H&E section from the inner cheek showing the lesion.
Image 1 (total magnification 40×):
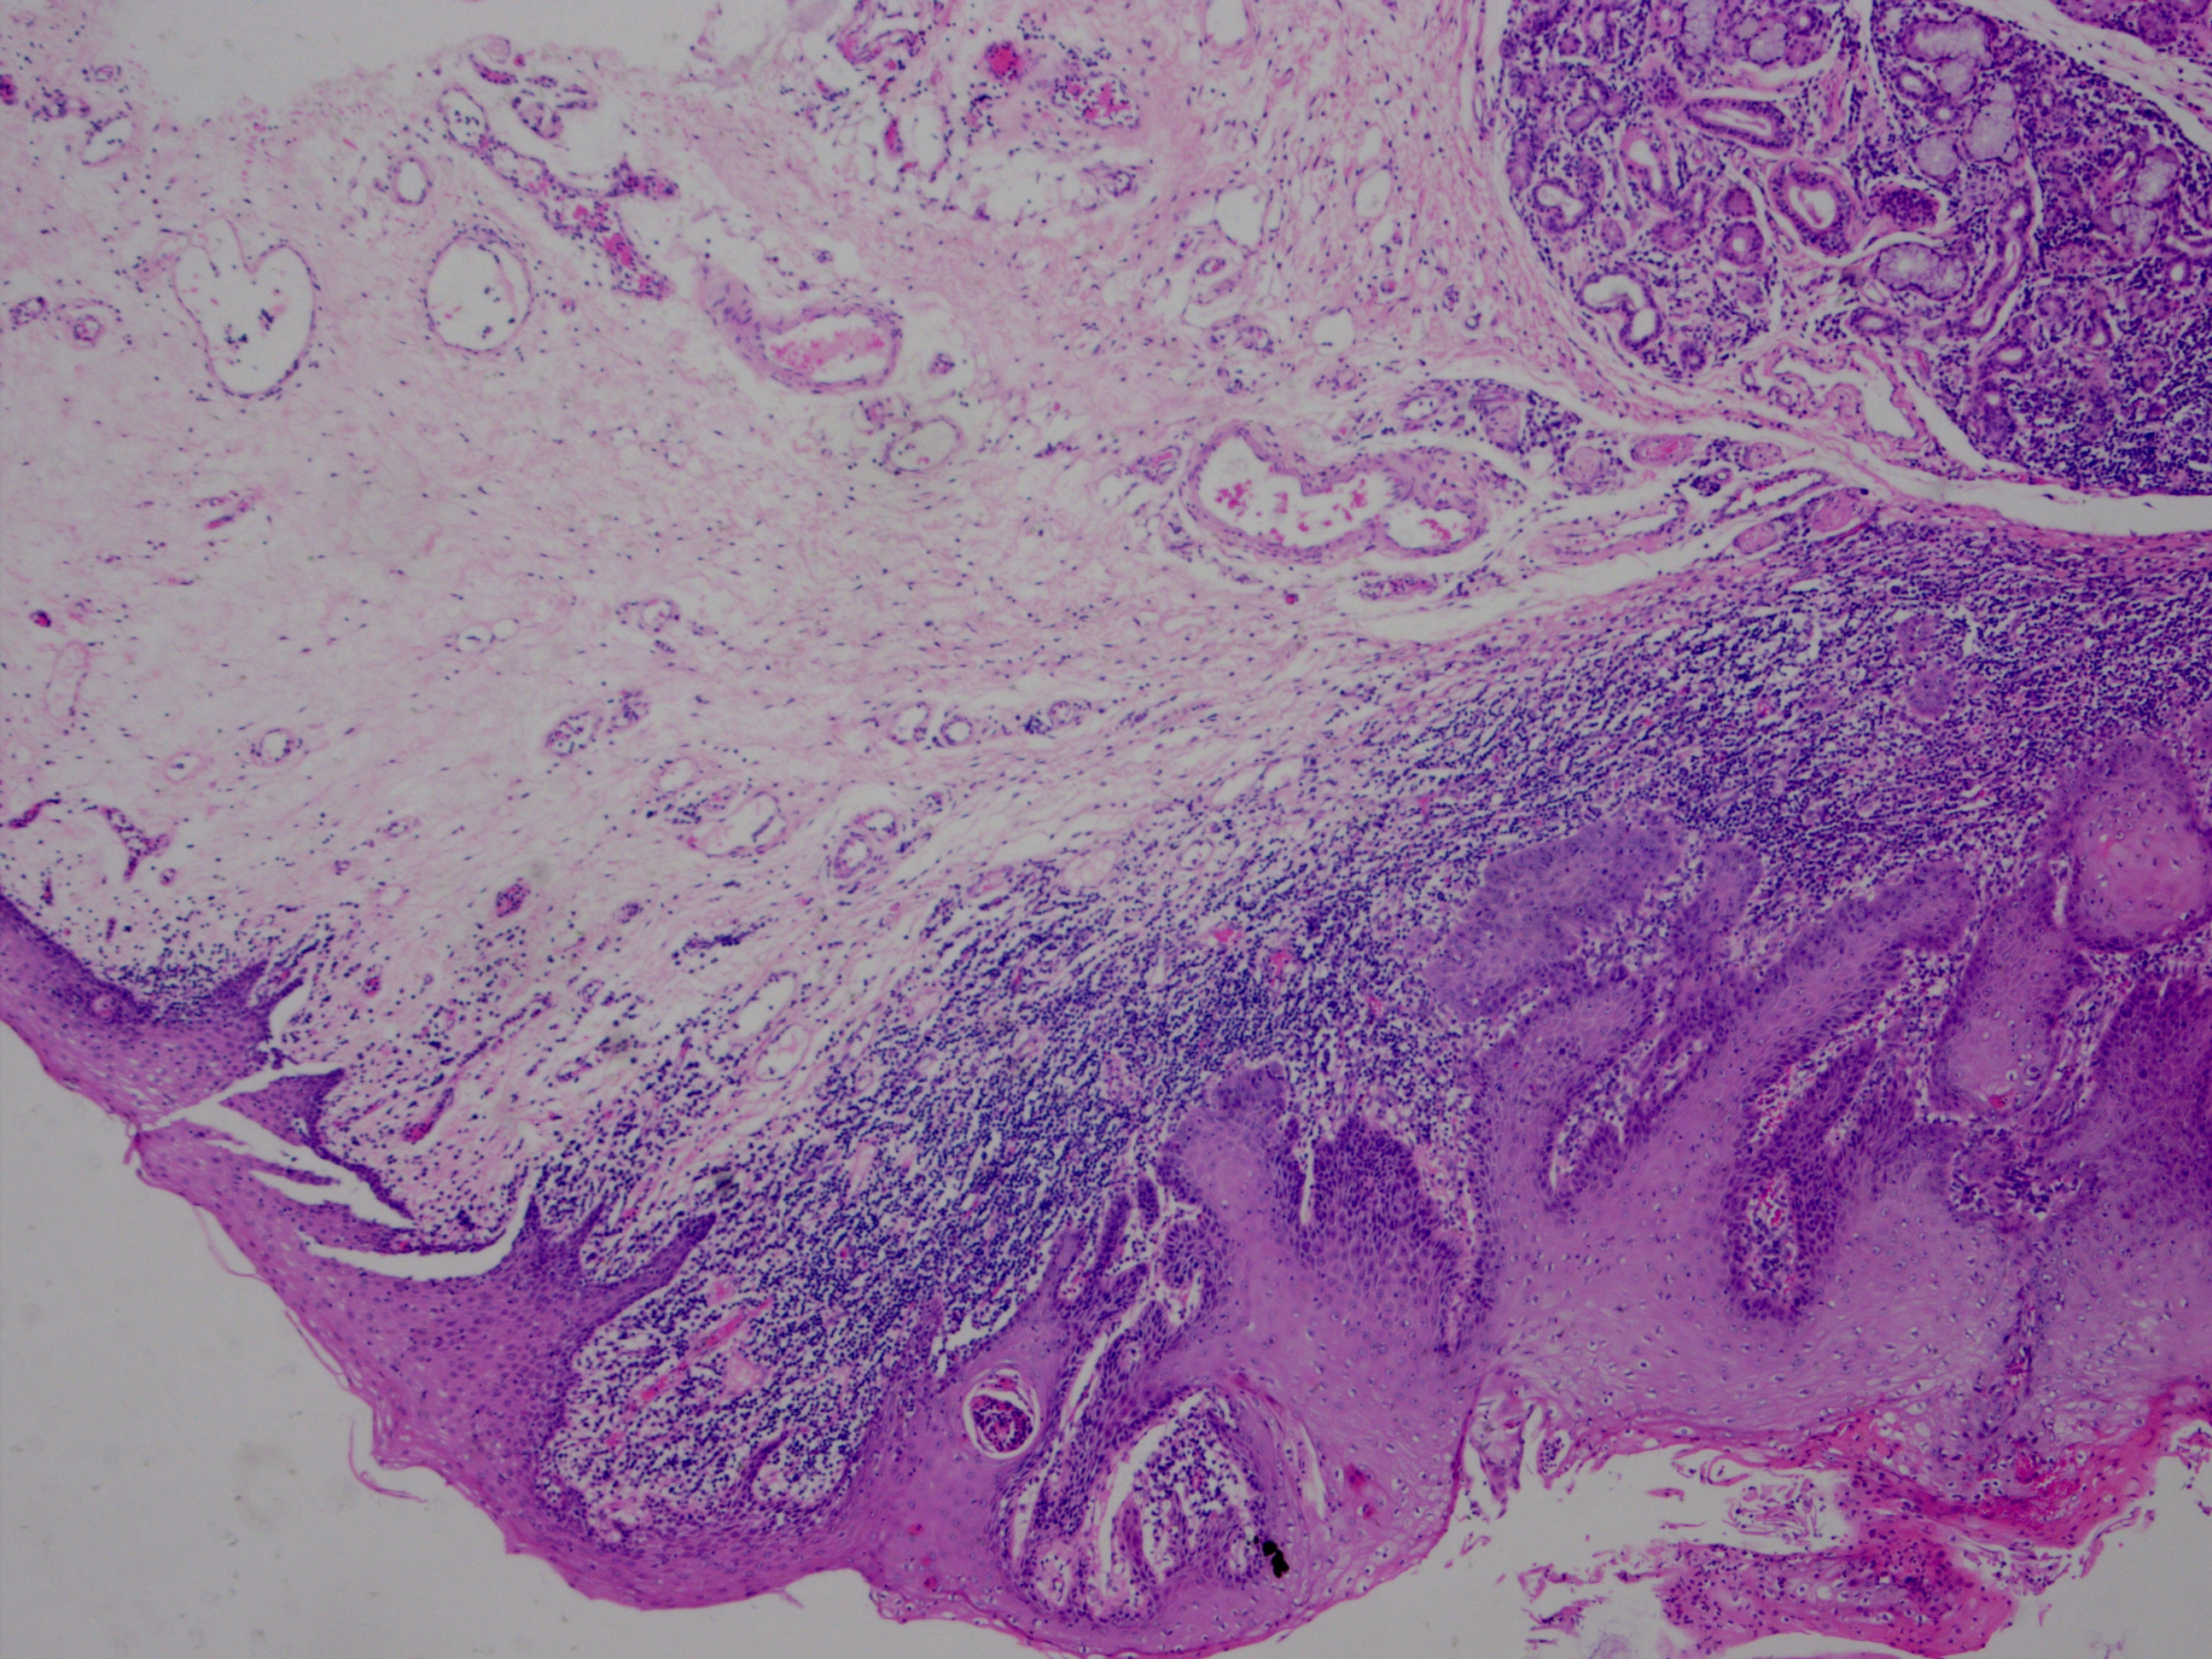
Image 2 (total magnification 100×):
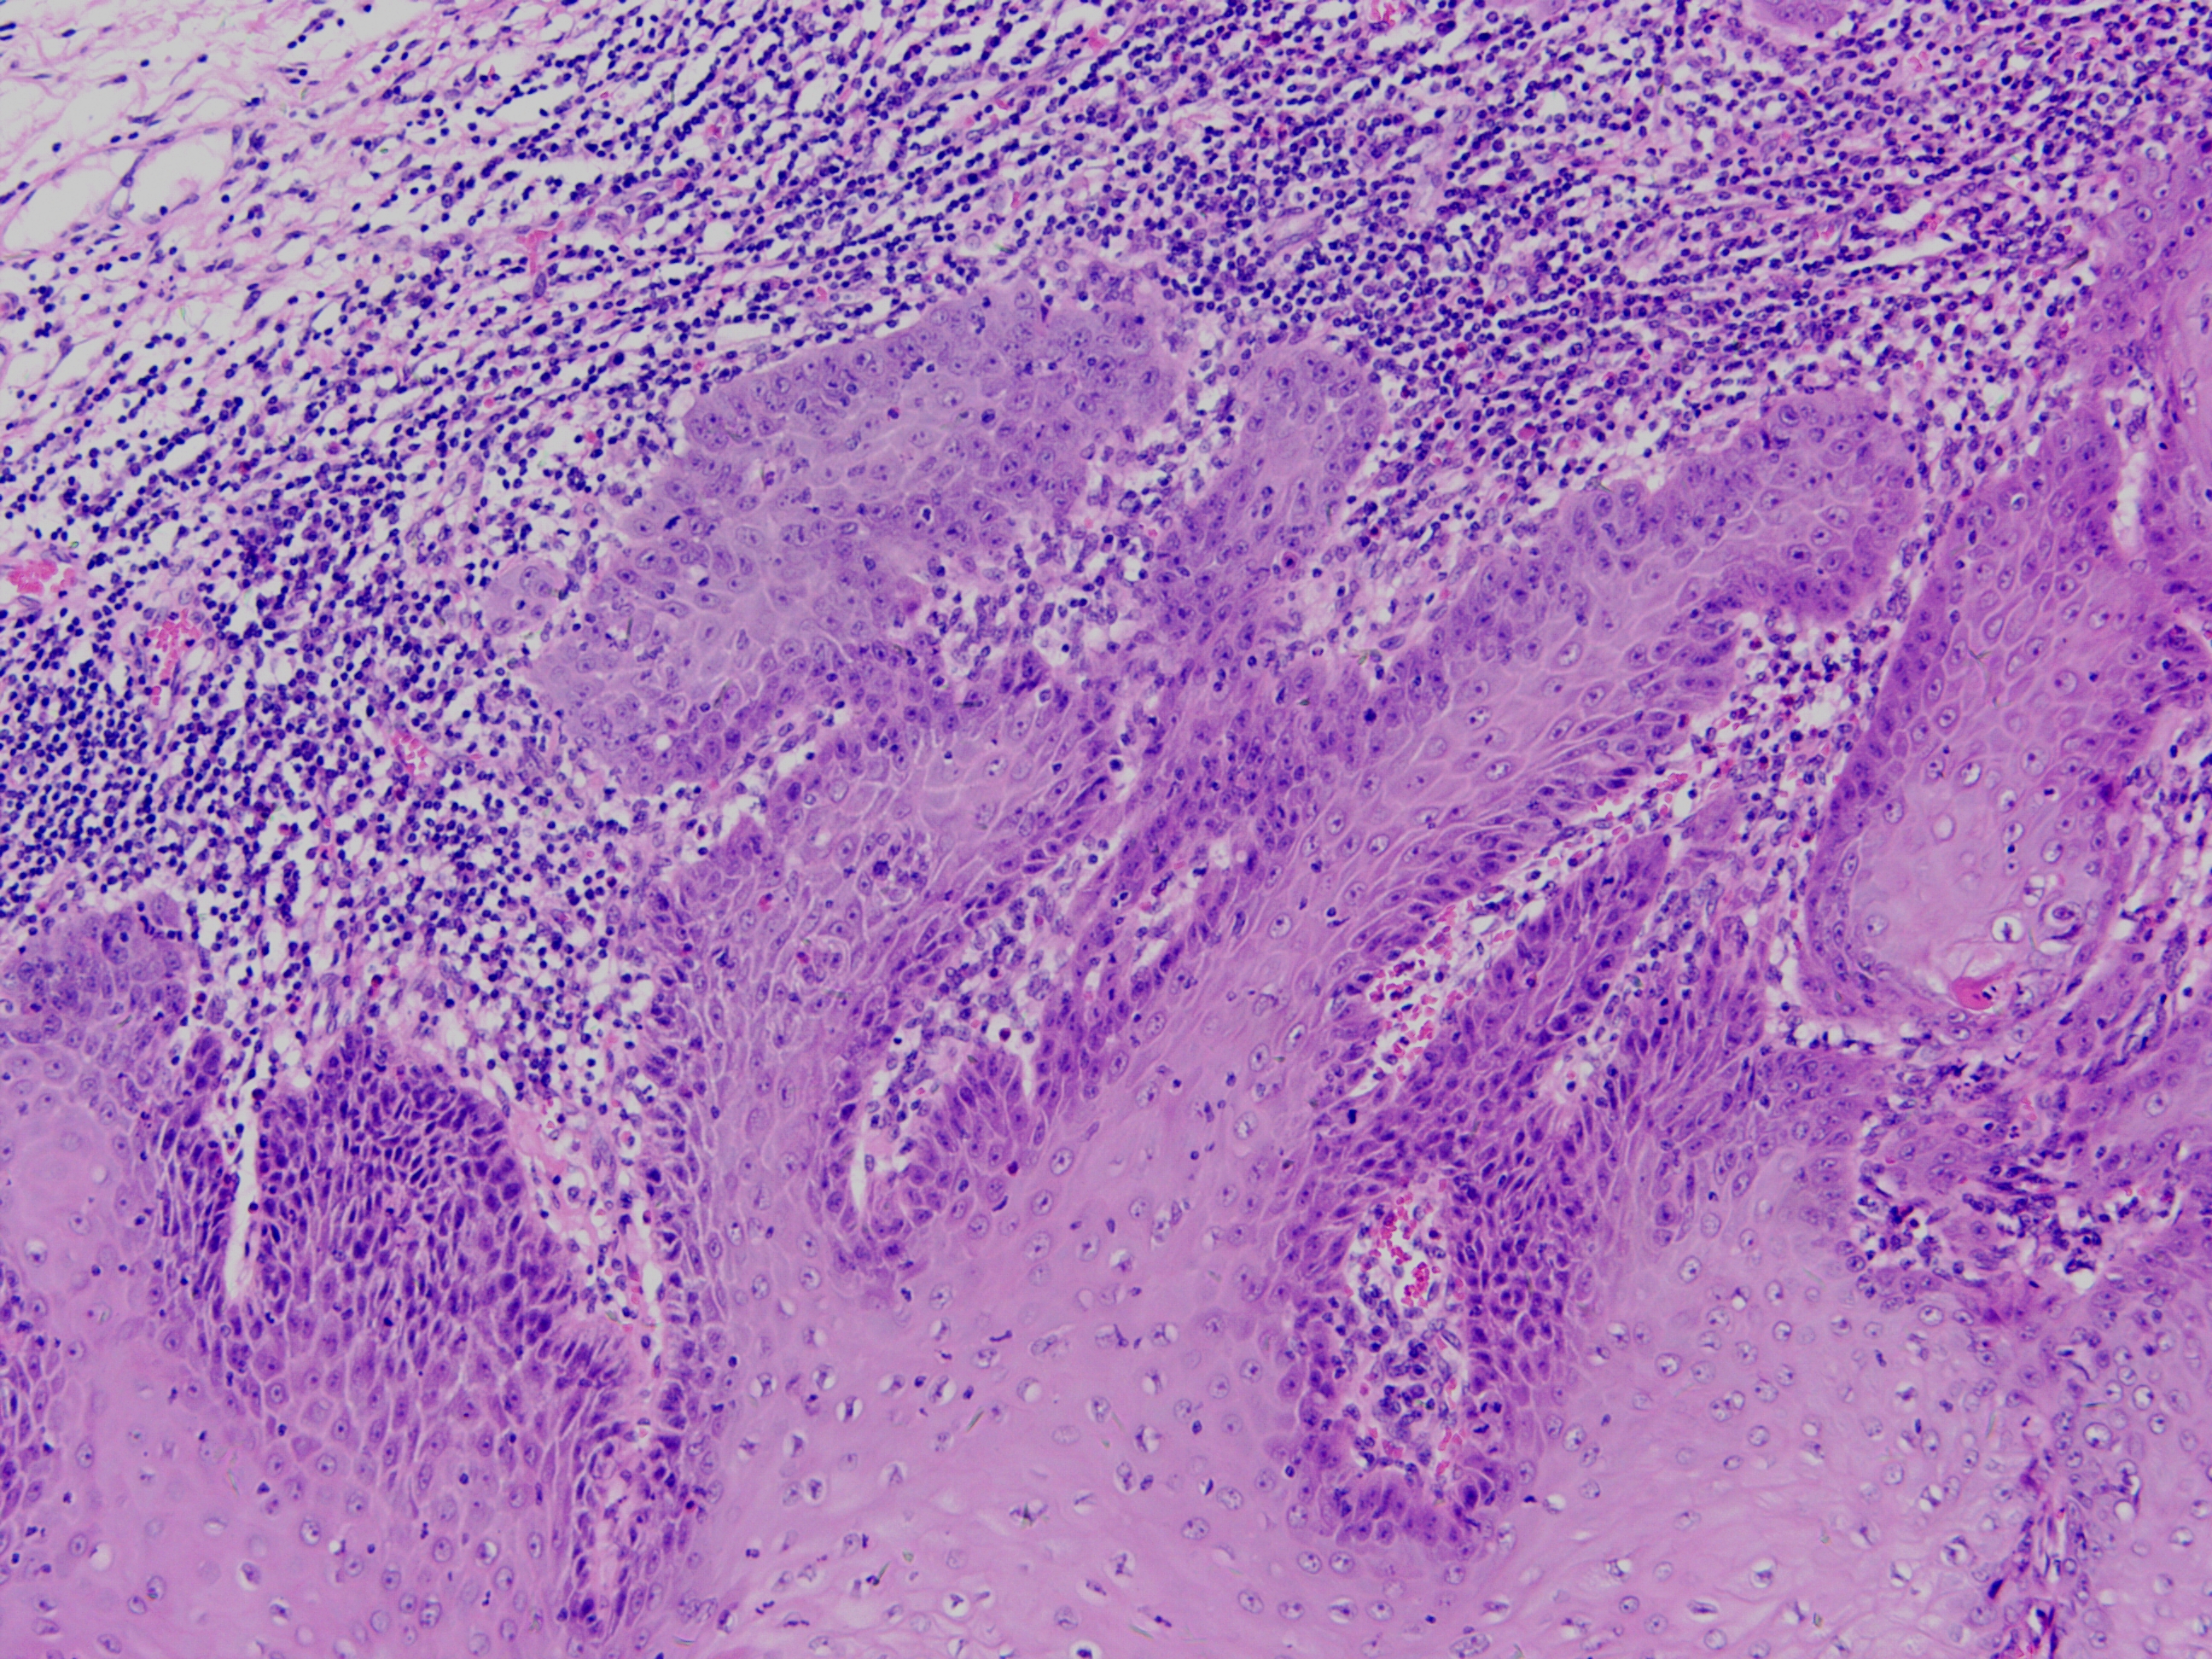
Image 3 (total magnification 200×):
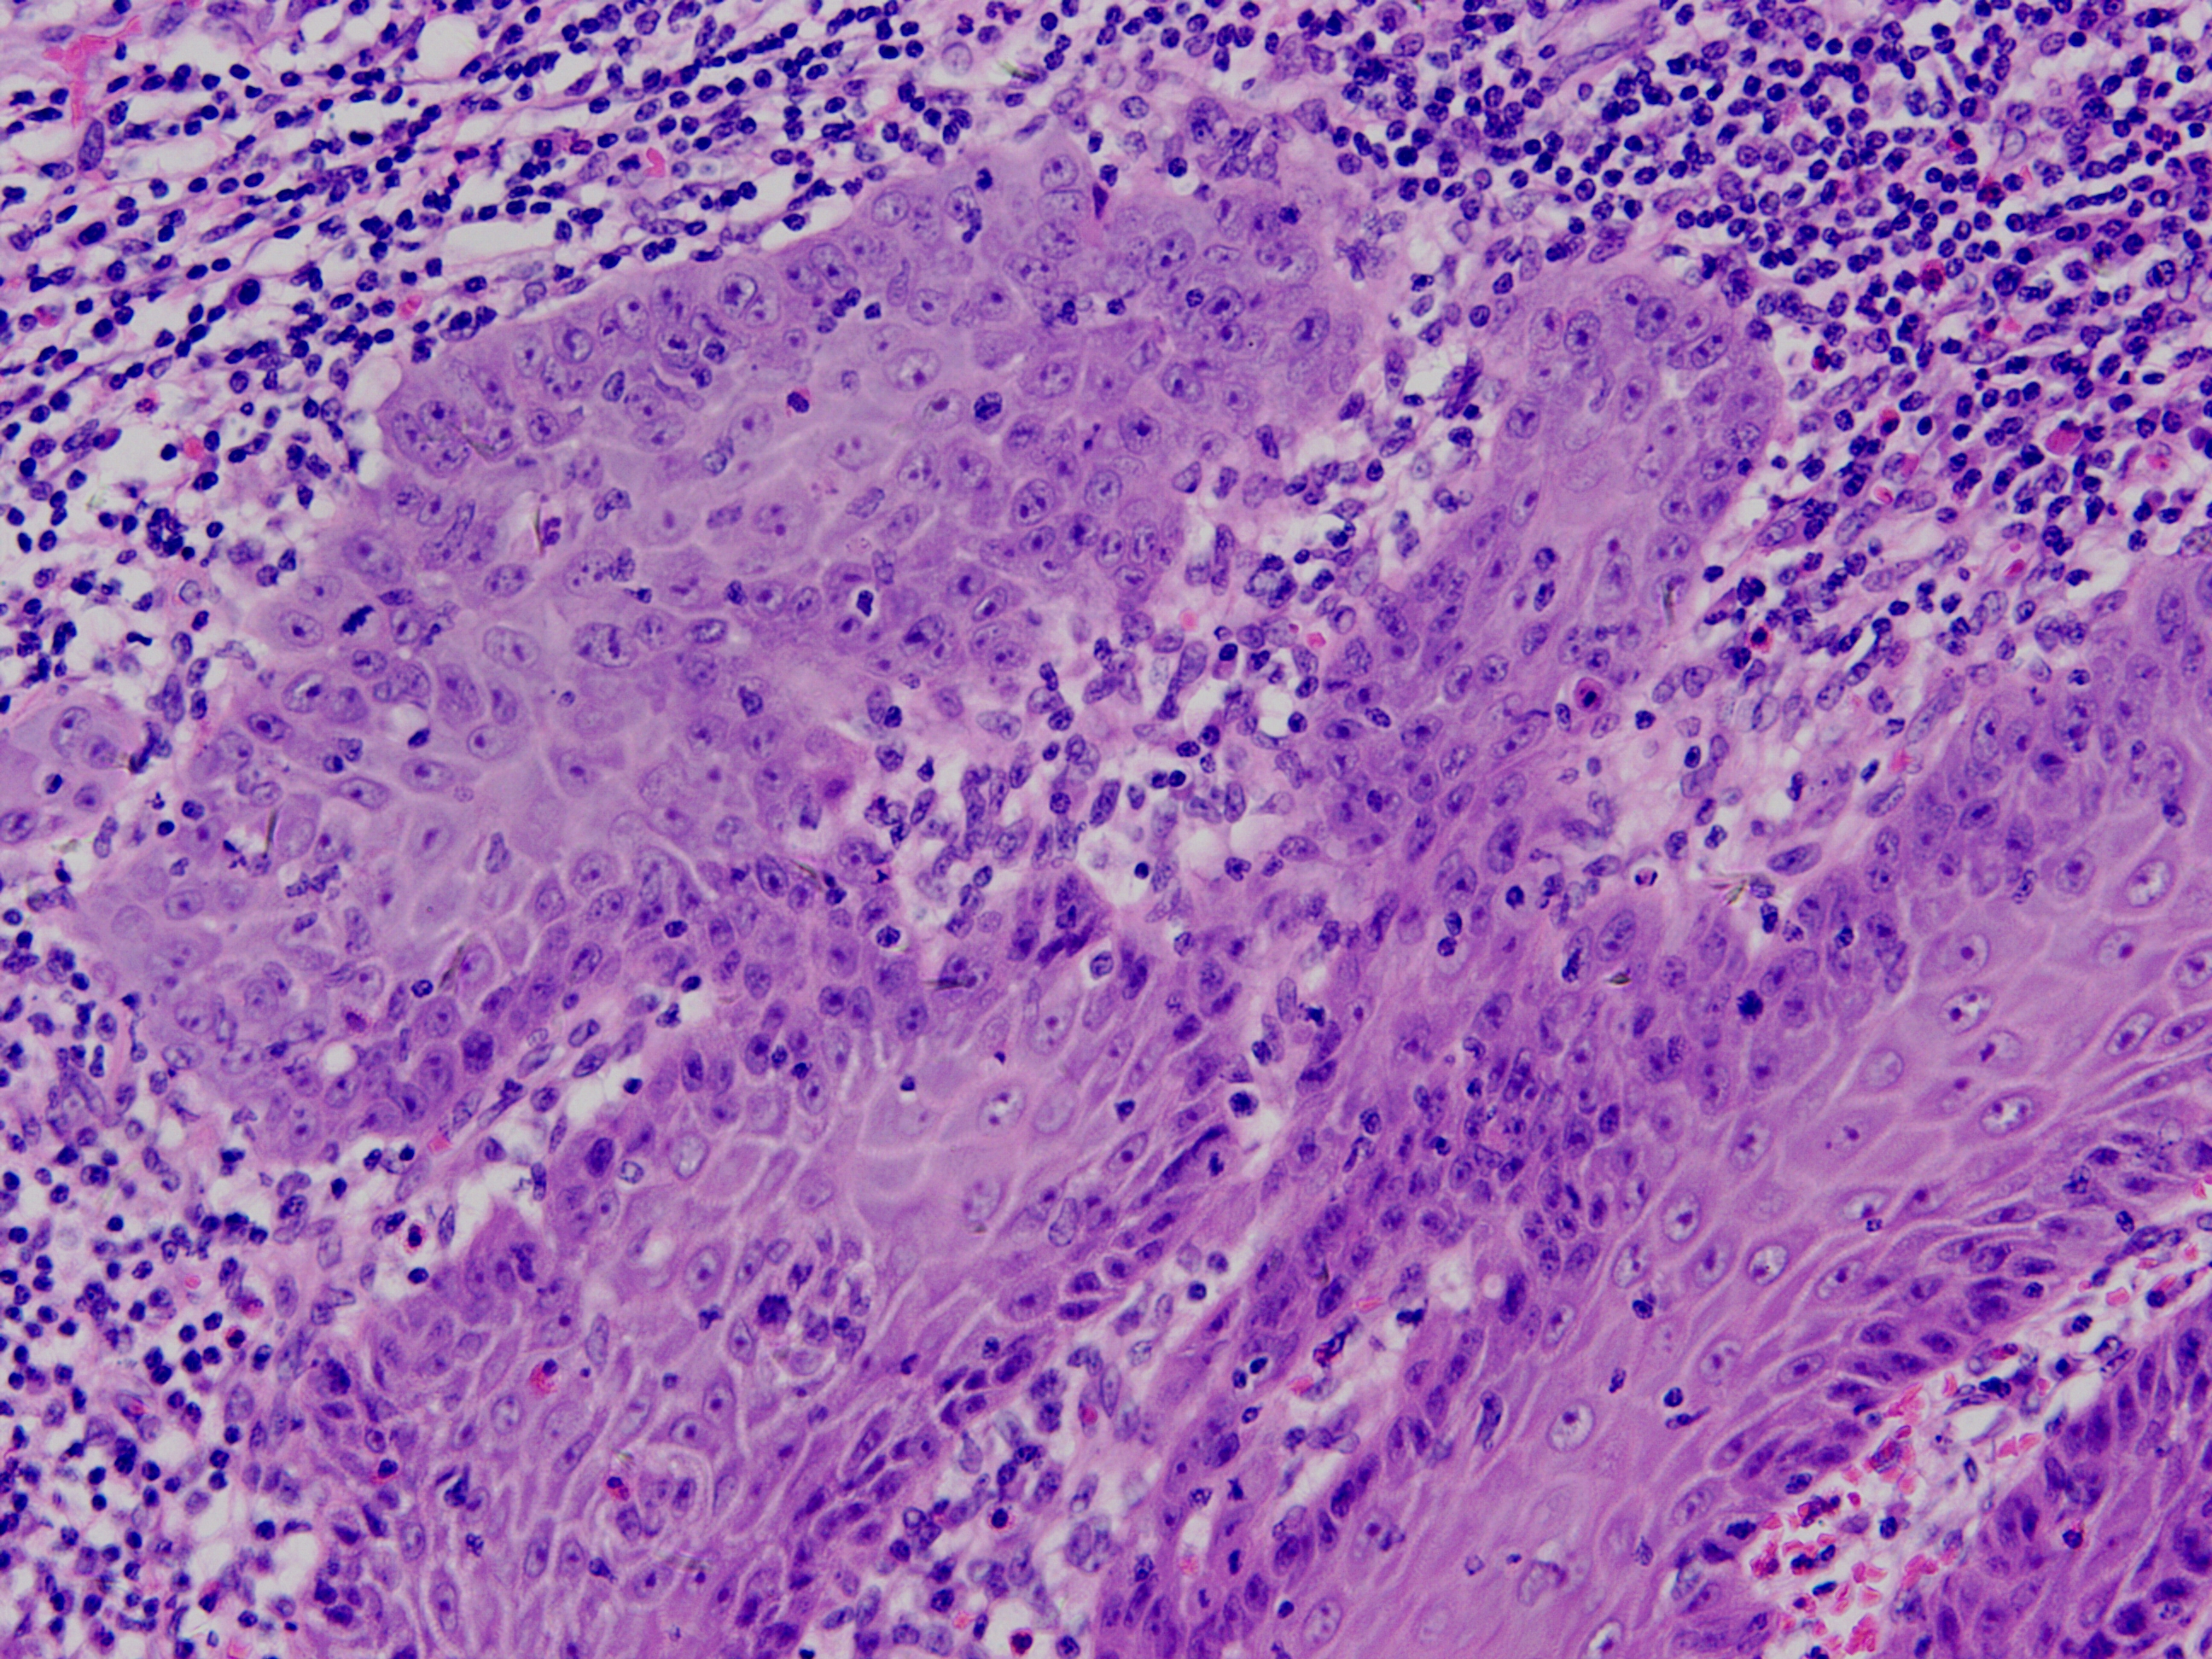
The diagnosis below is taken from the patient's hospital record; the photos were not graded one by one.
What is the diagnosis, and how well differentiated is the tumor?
Well differentiated squamous cell carcinoma of the inner cheek.